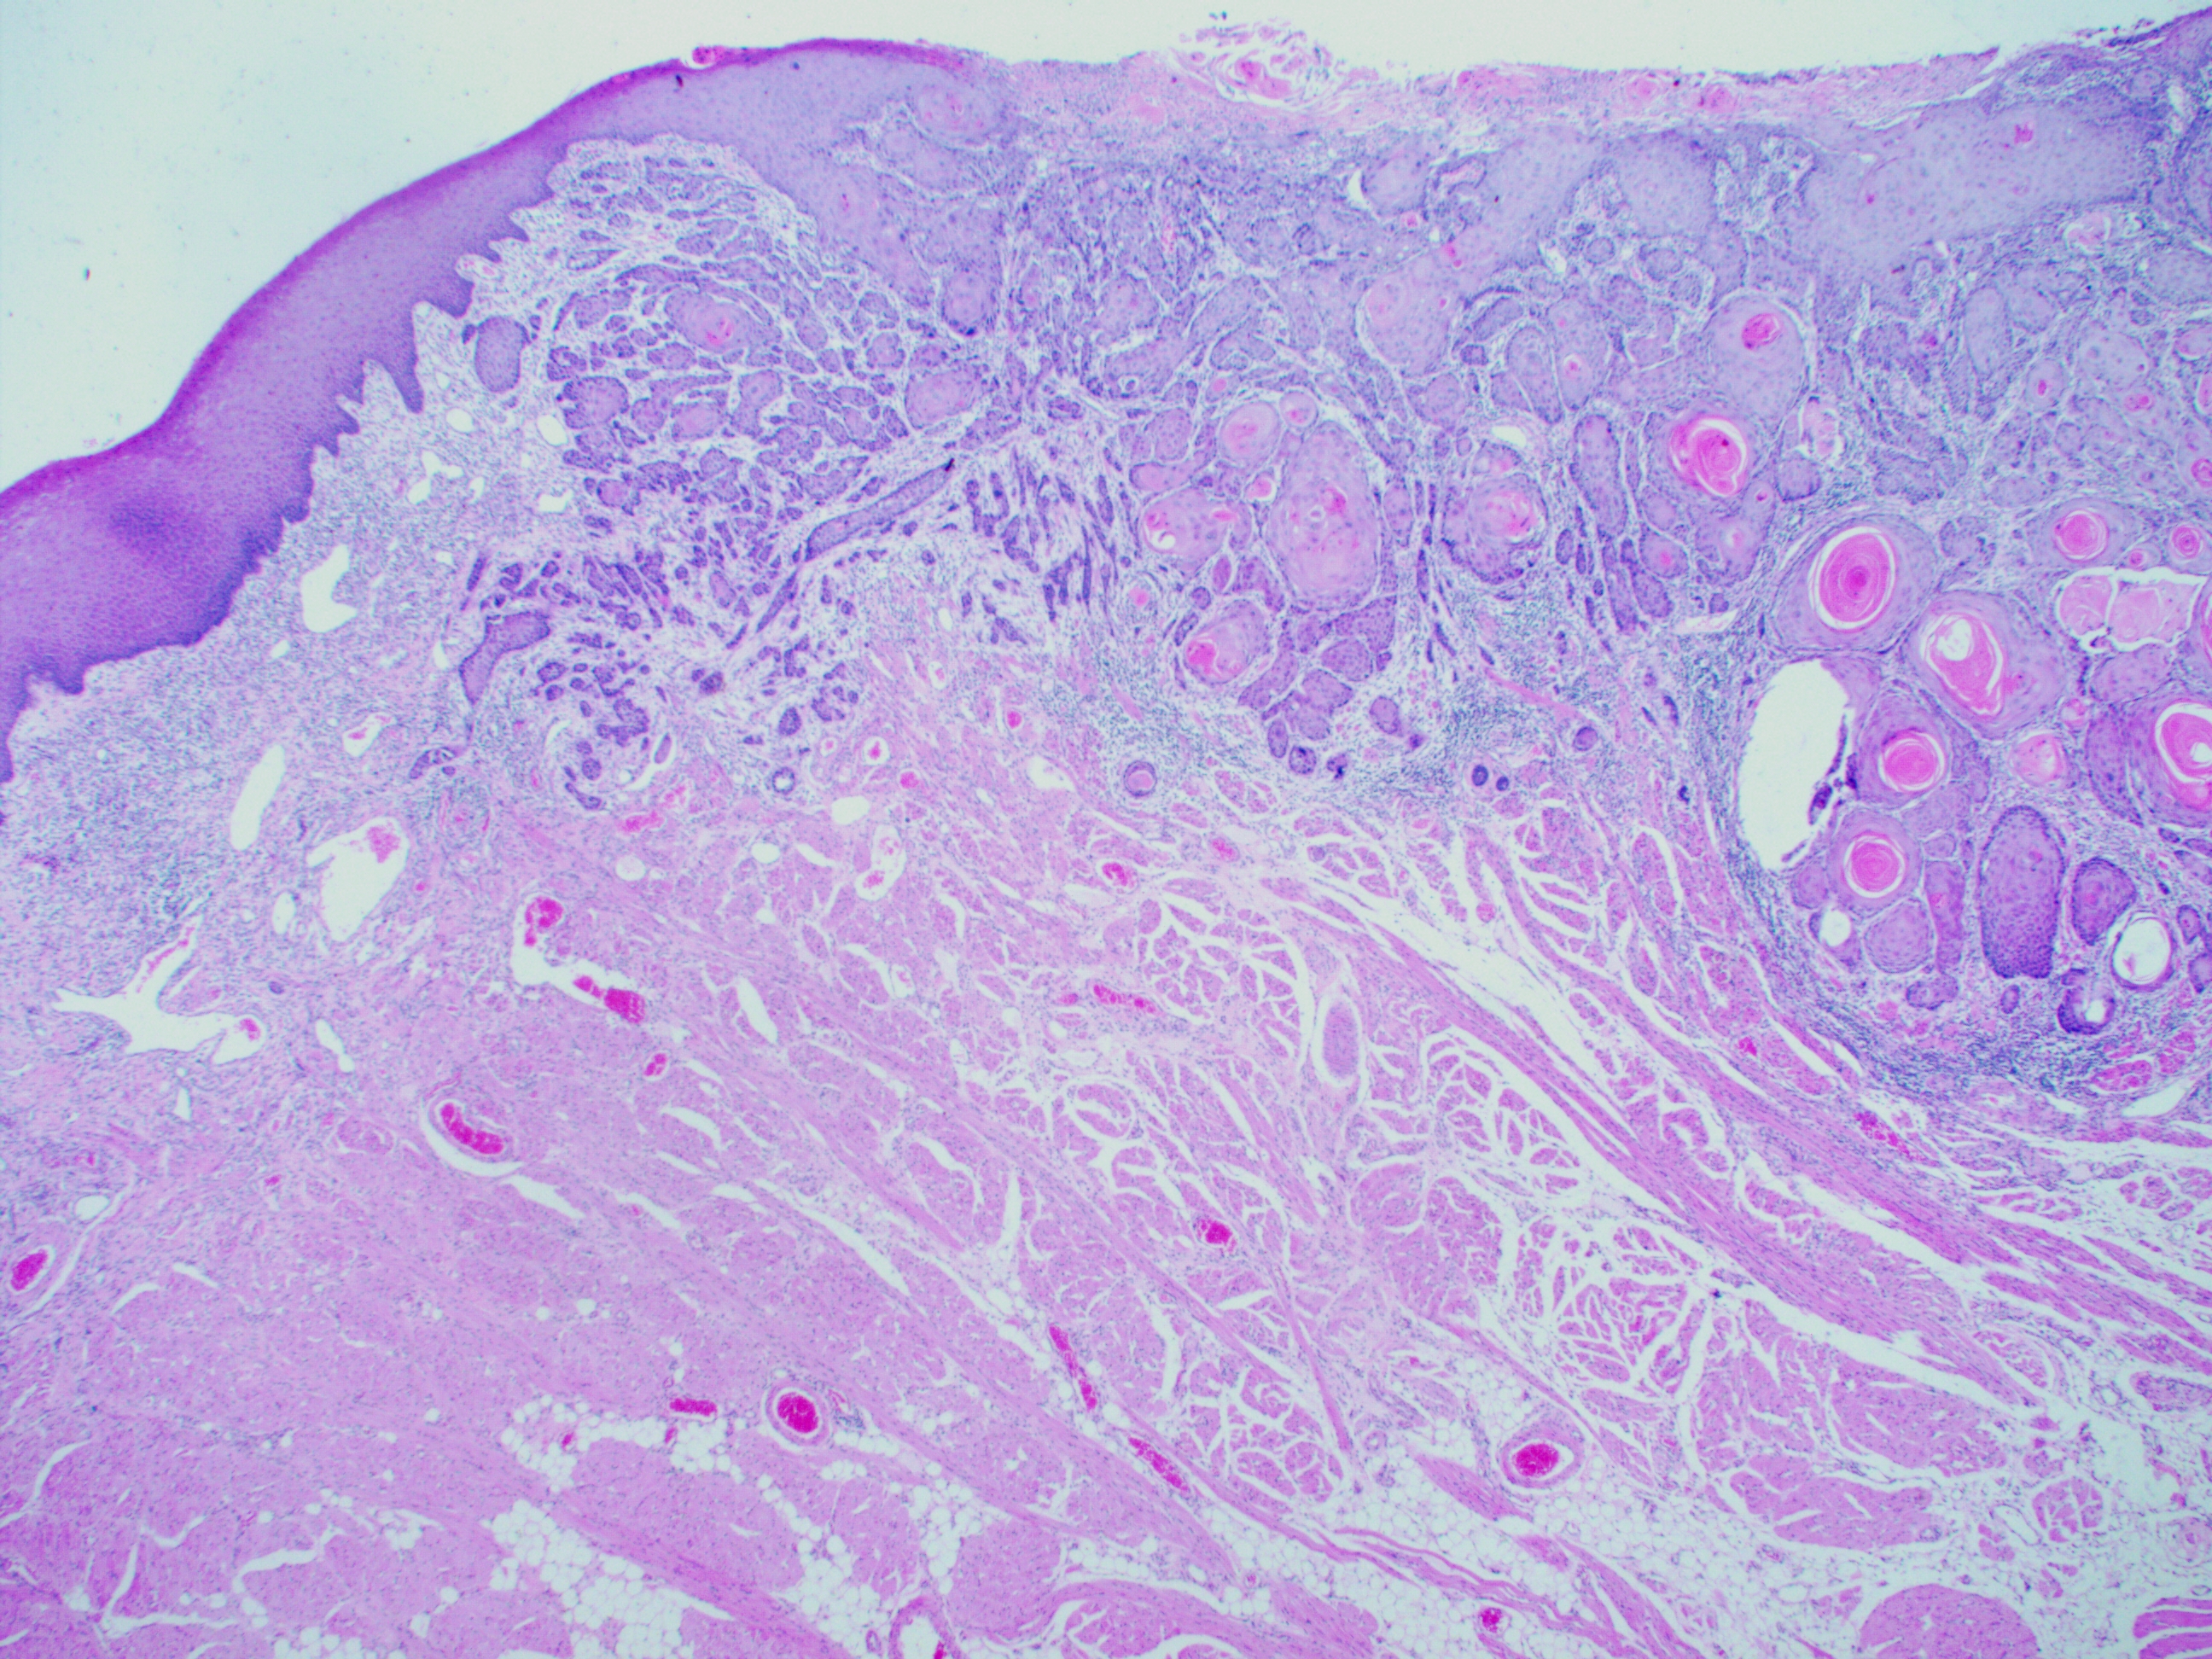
View 1: original magnification x20.
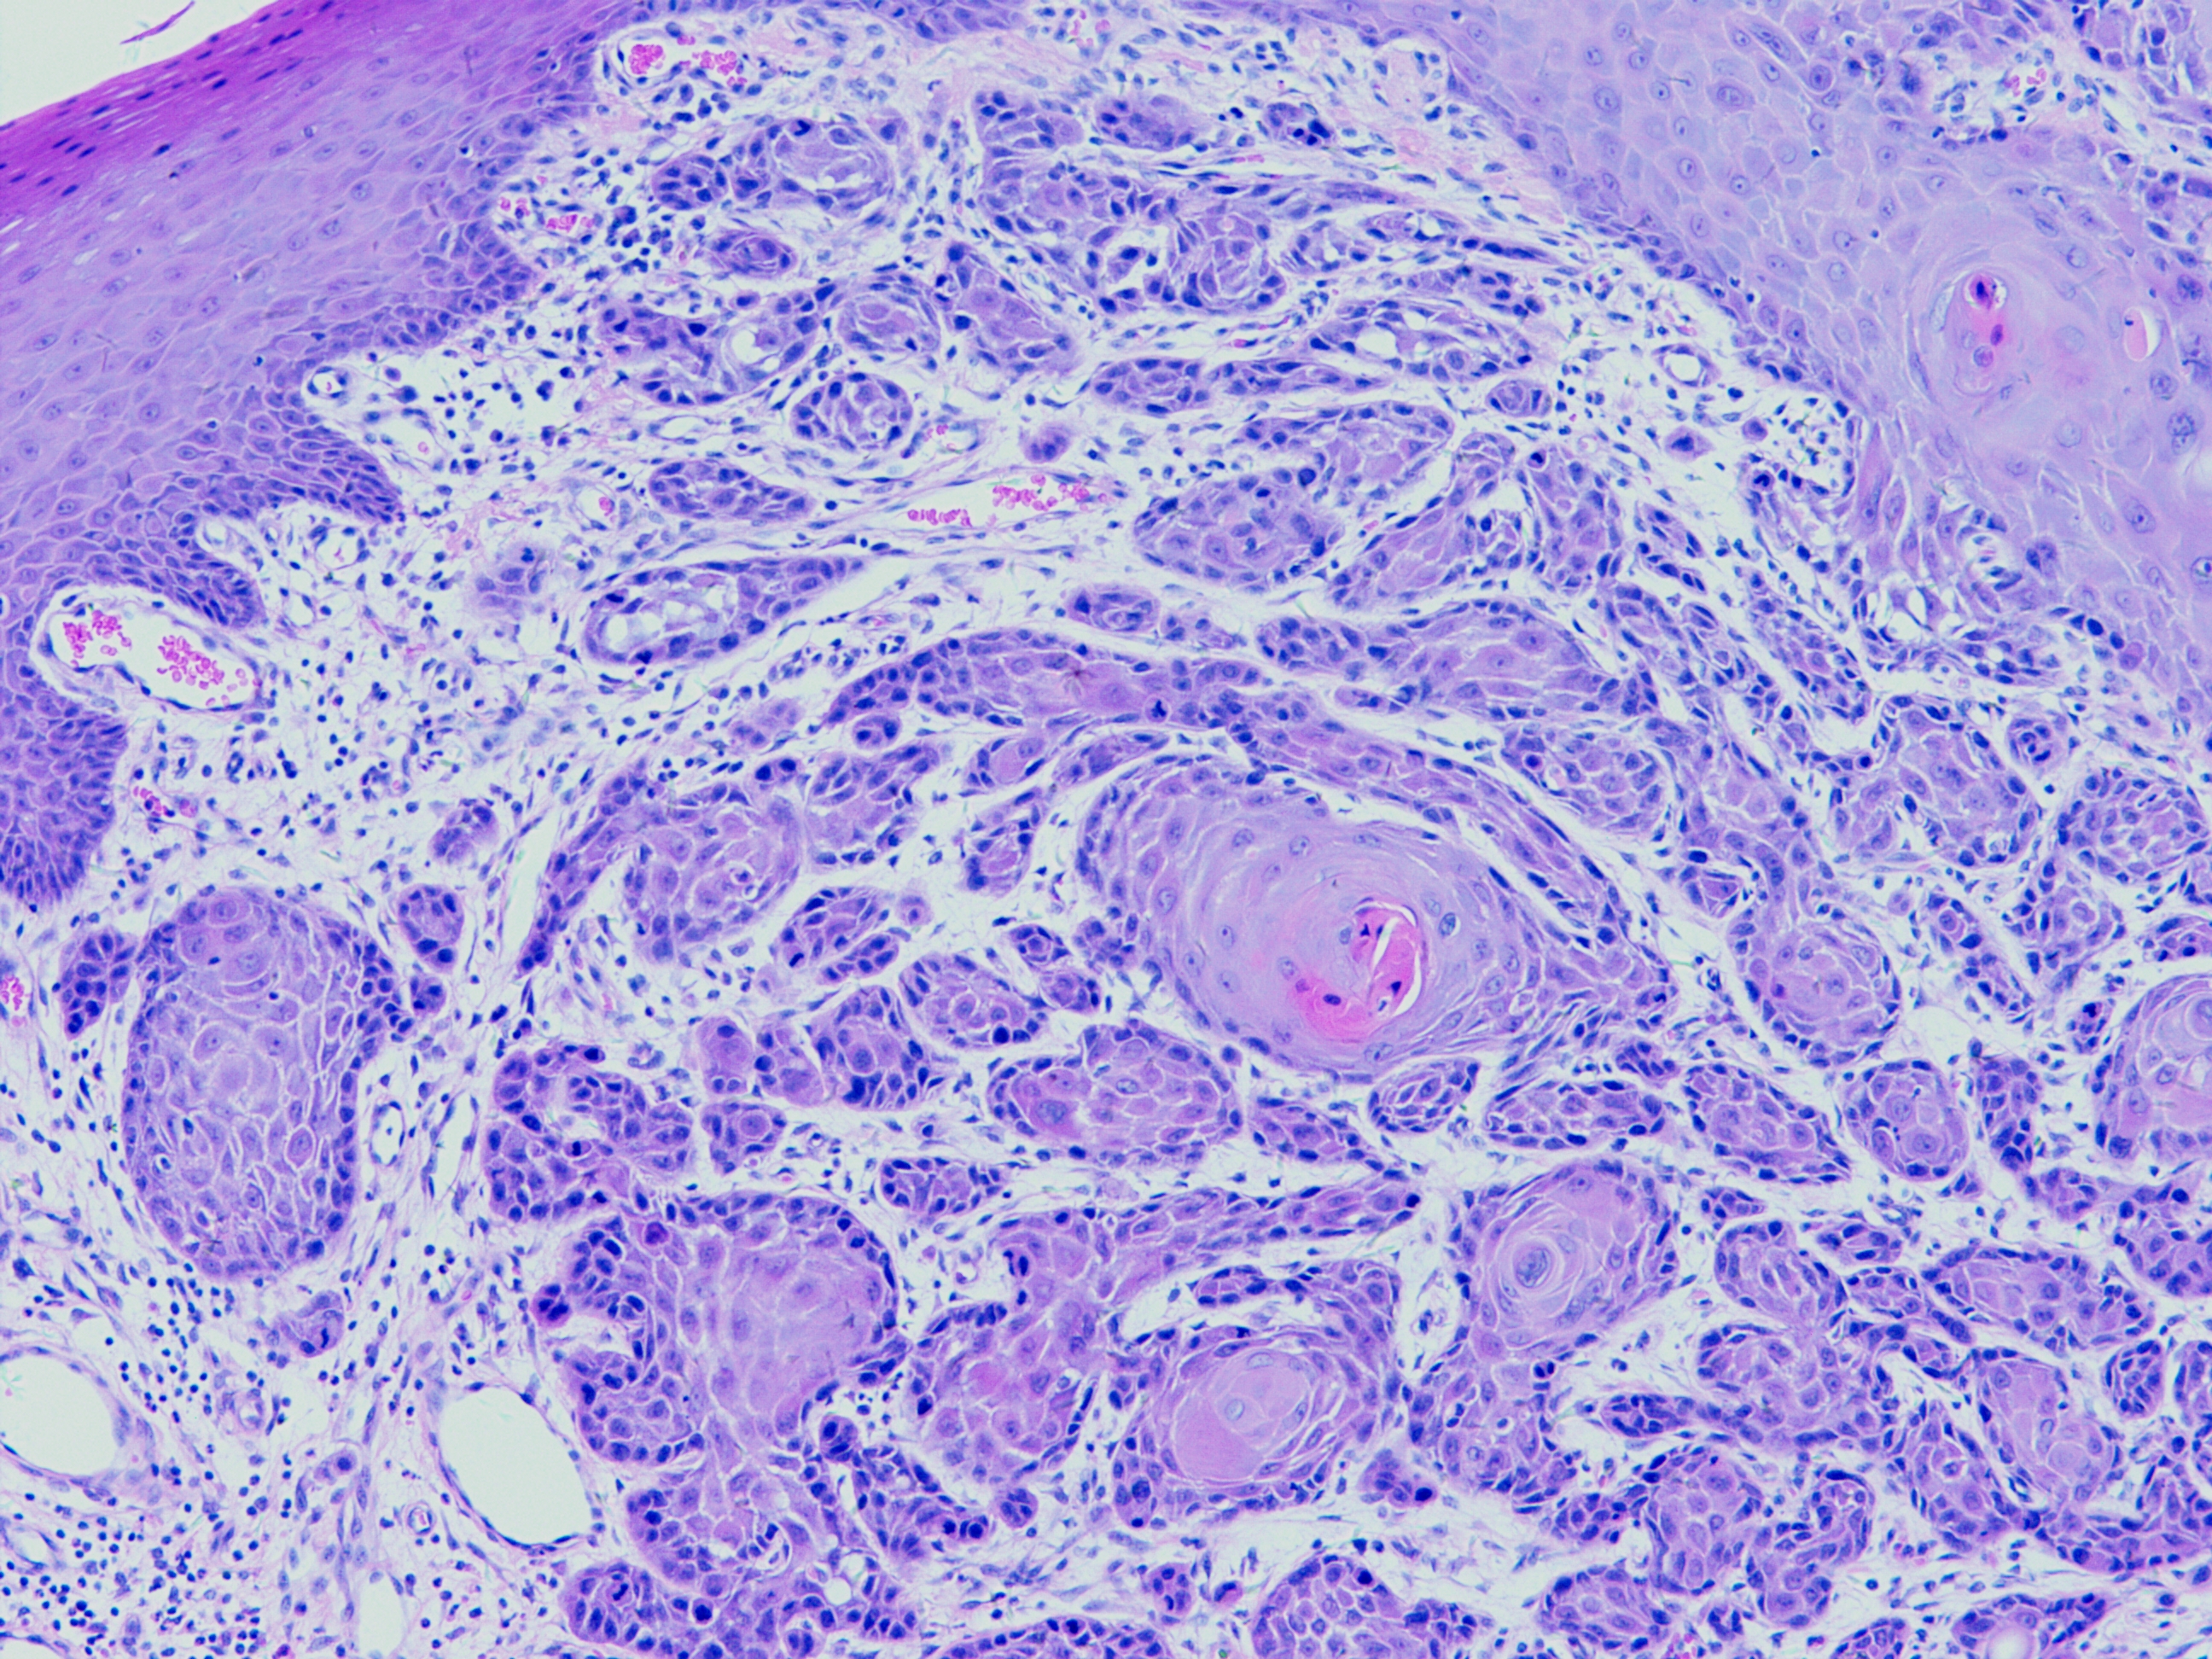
View 2: original magnification x100.
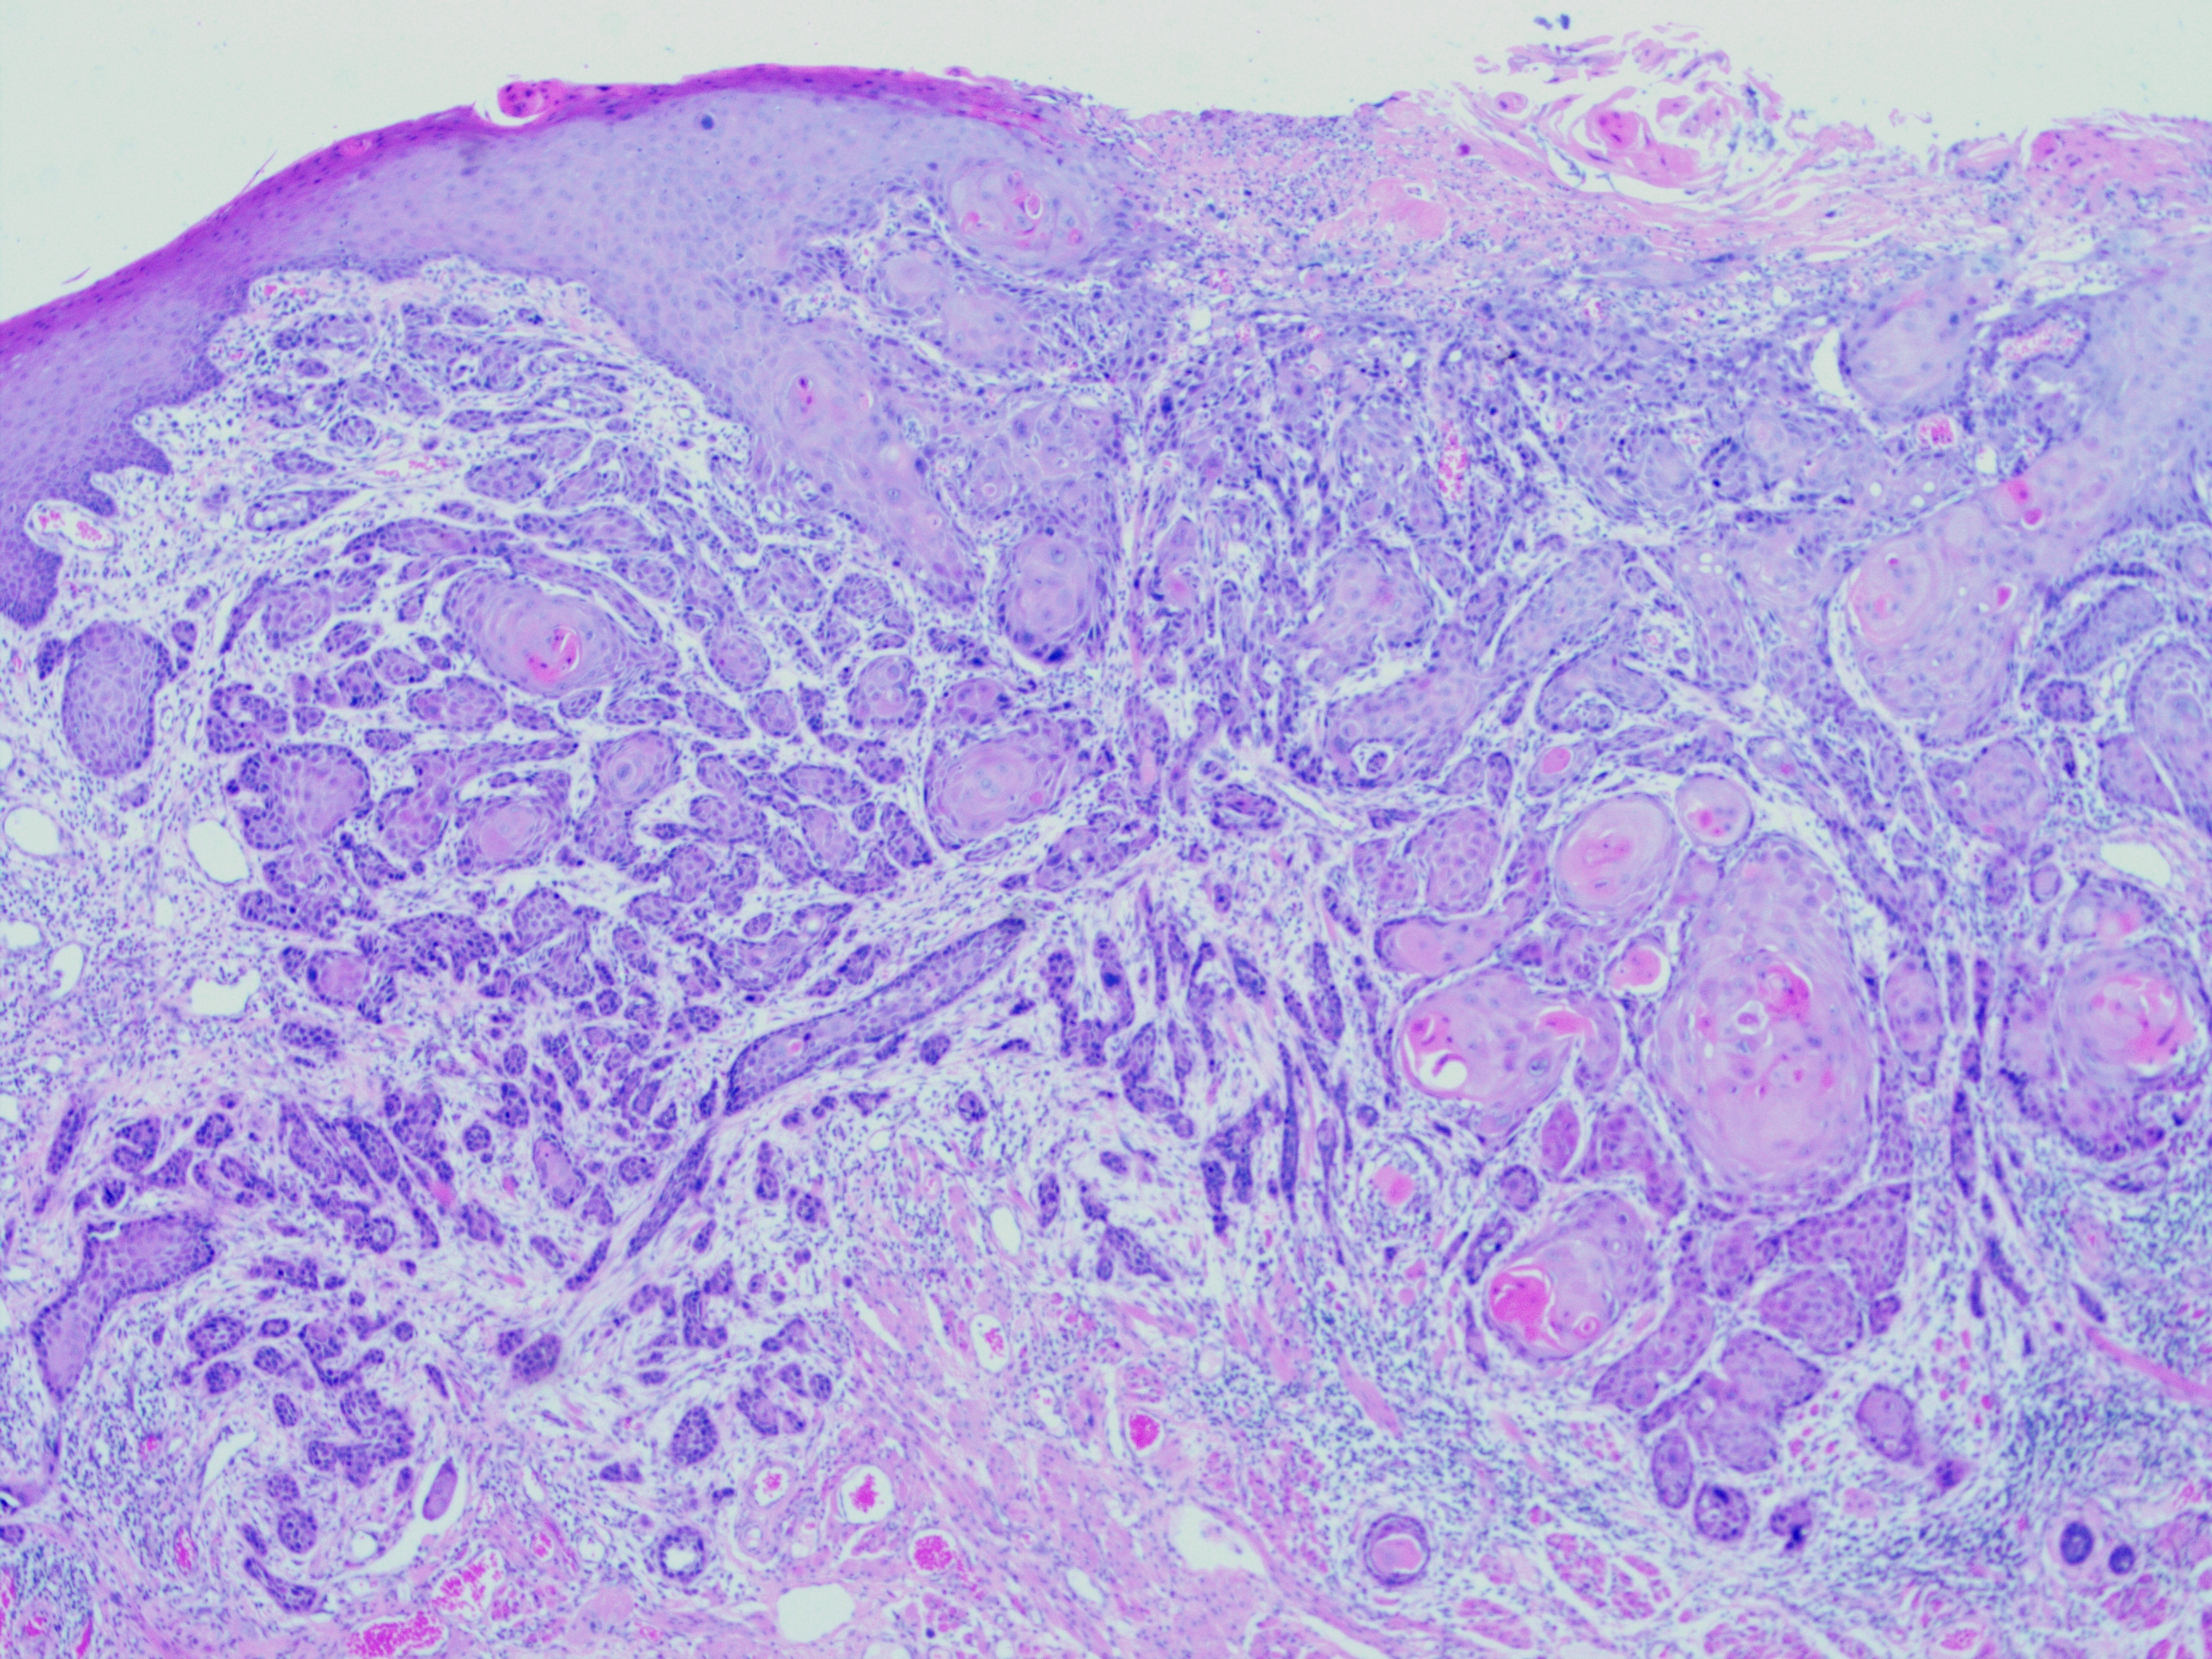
View 3: original magnification x40.
Formalin-fixed, paraffin-embedded tissue from the tongue, stained with H&E; three views of one area from the tumor.
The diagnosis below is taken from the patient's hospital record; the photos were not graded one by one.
Pathology gave a diagnosis of well differentiated squamous cell carcinoma of the tongue.